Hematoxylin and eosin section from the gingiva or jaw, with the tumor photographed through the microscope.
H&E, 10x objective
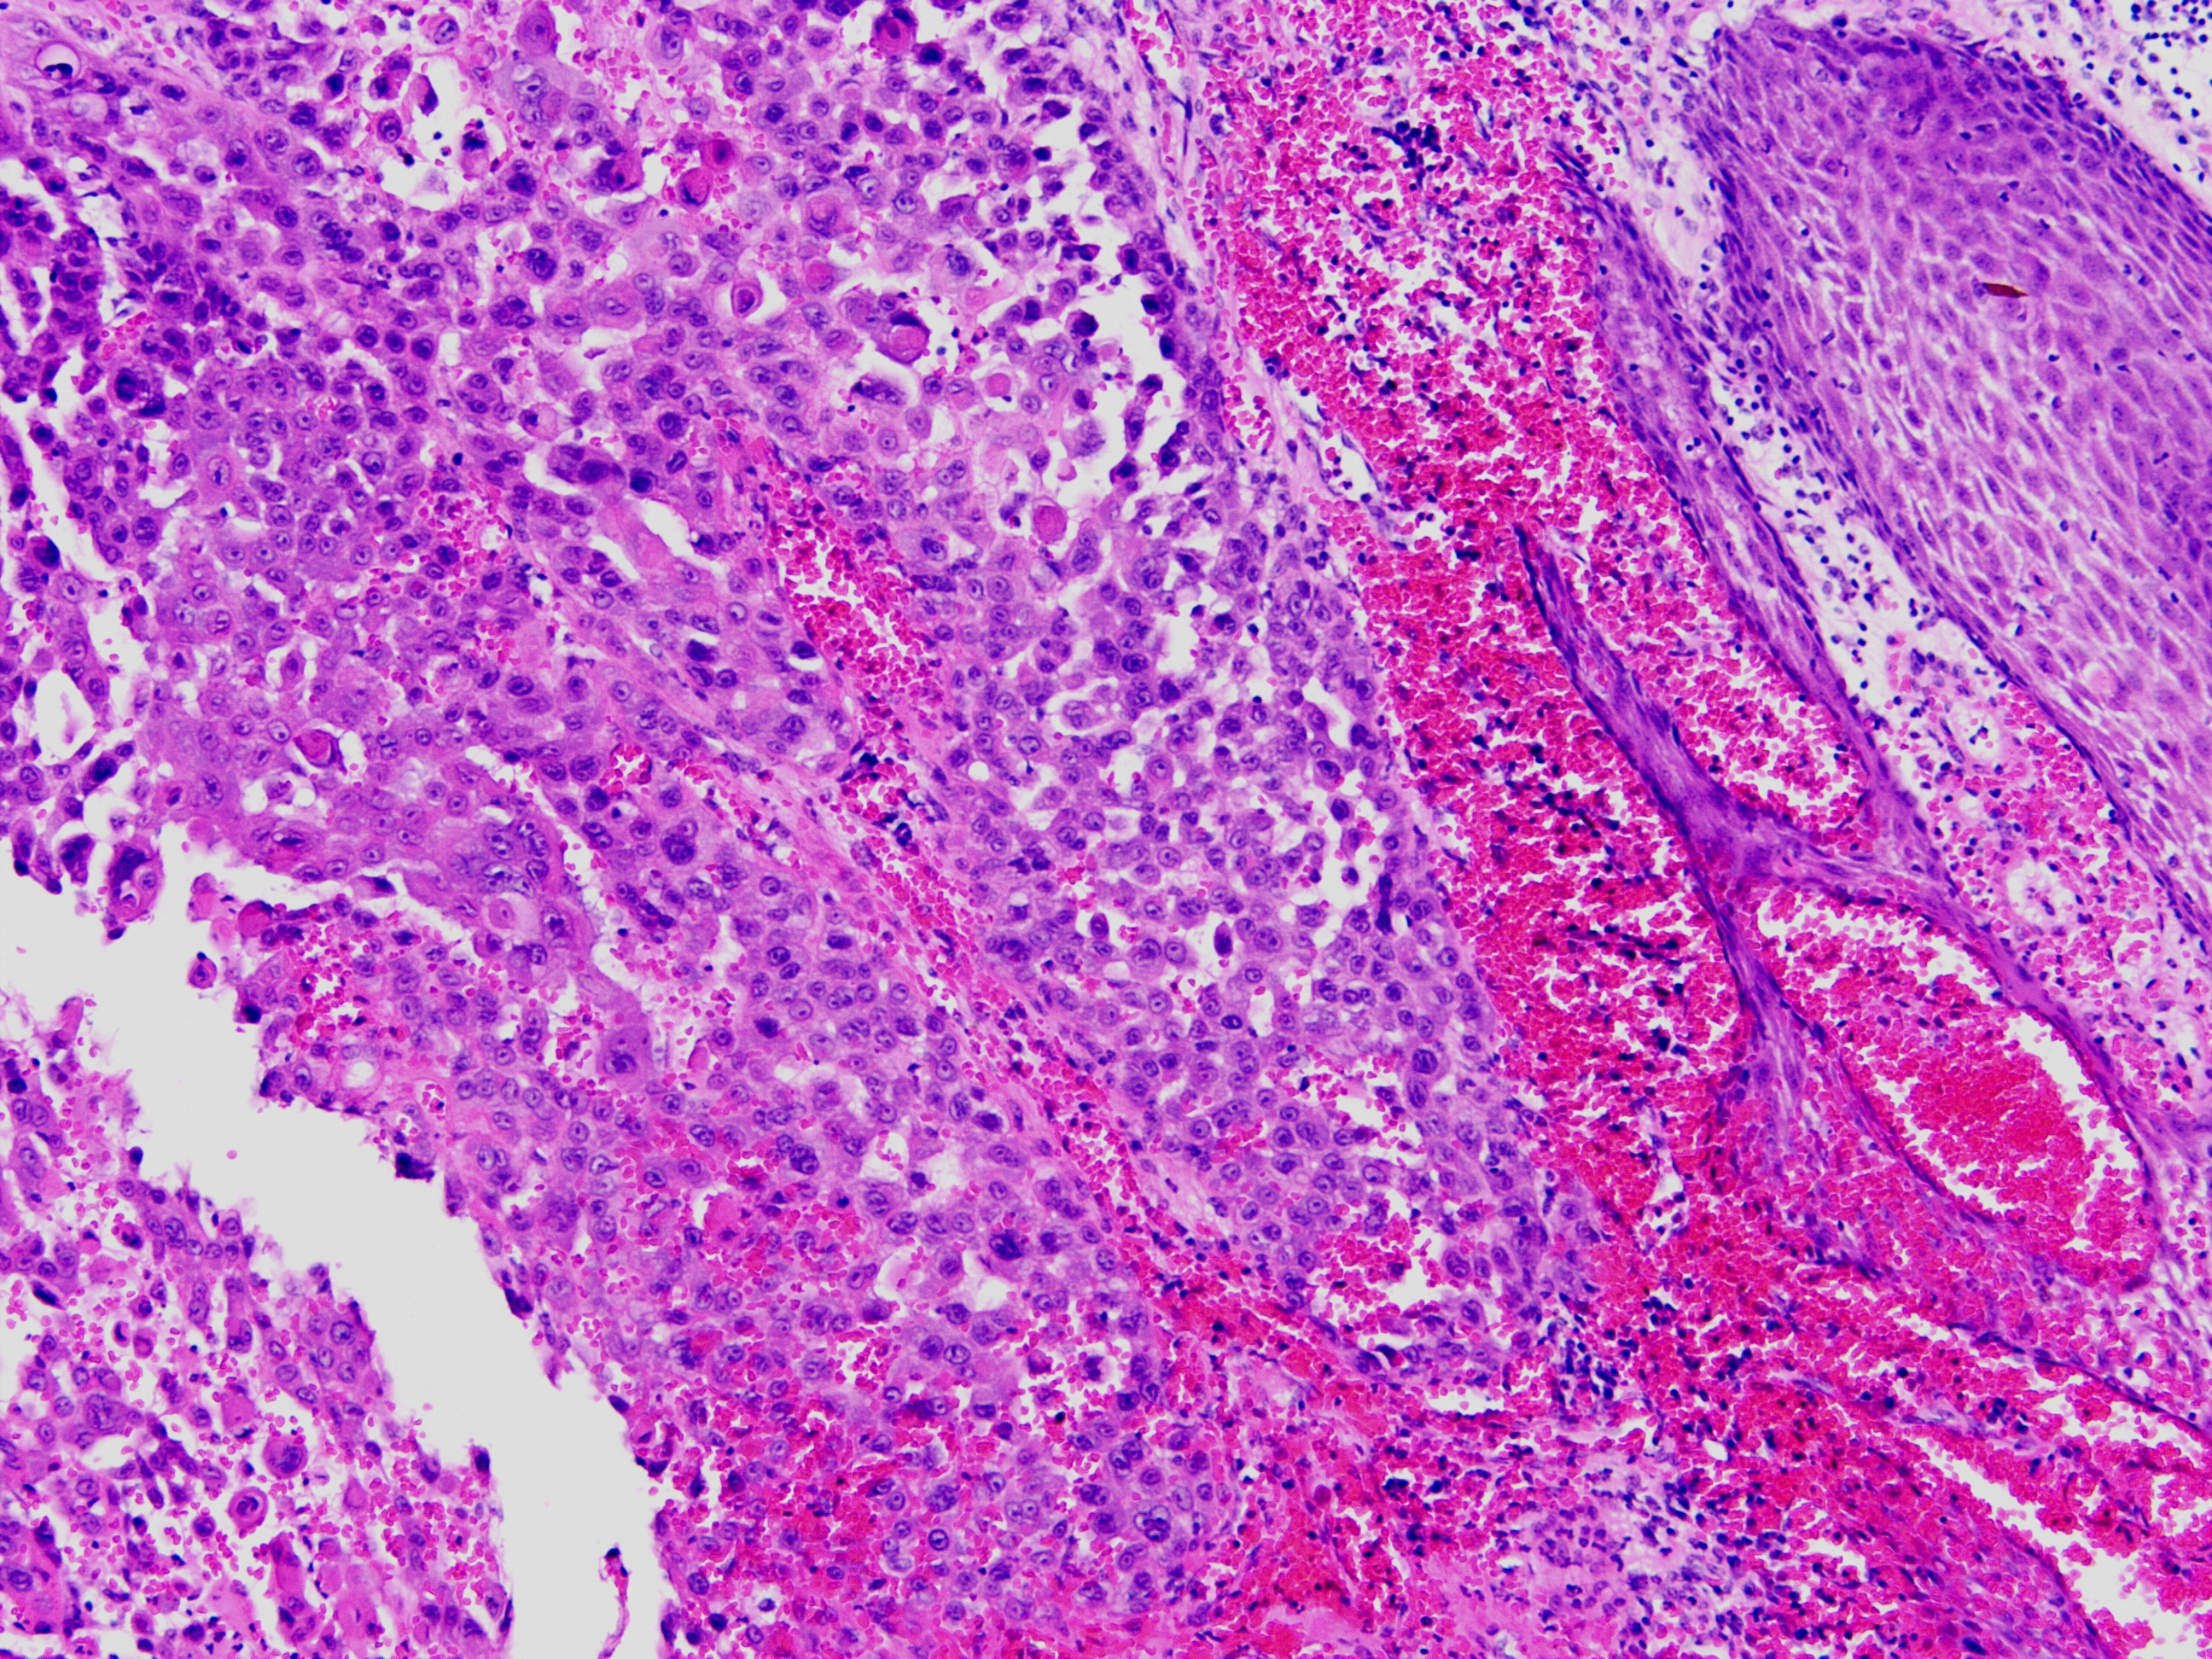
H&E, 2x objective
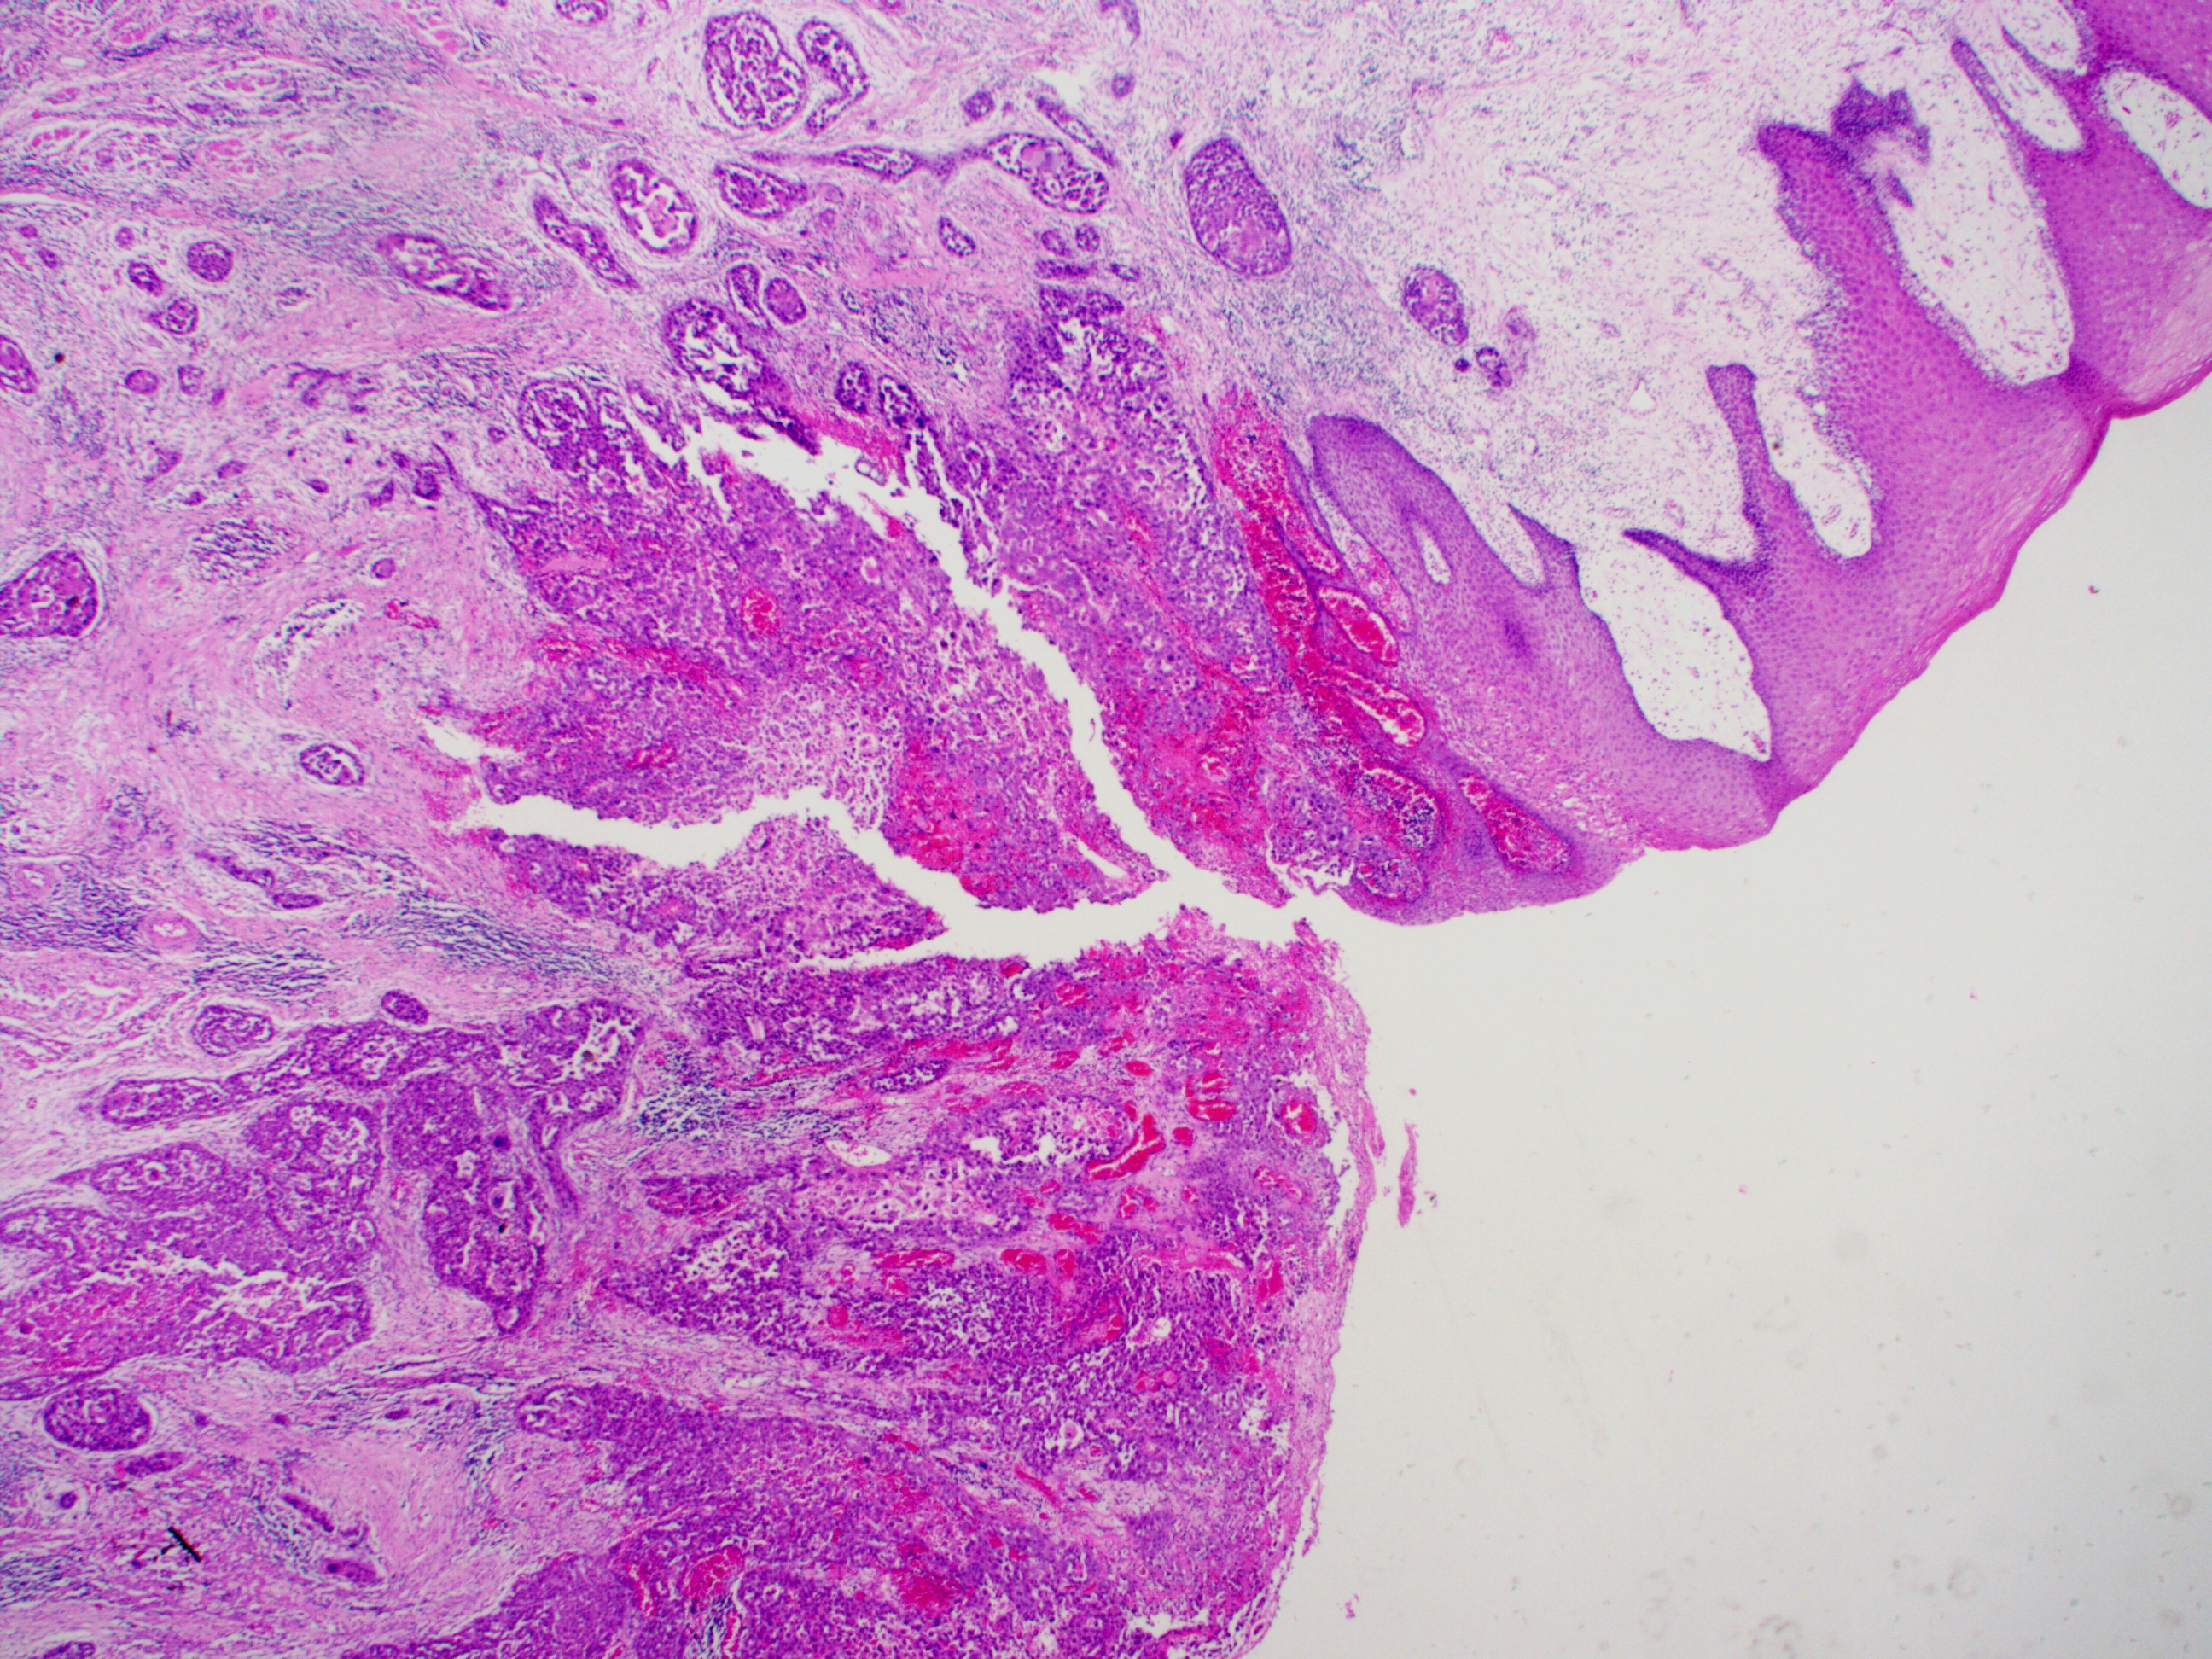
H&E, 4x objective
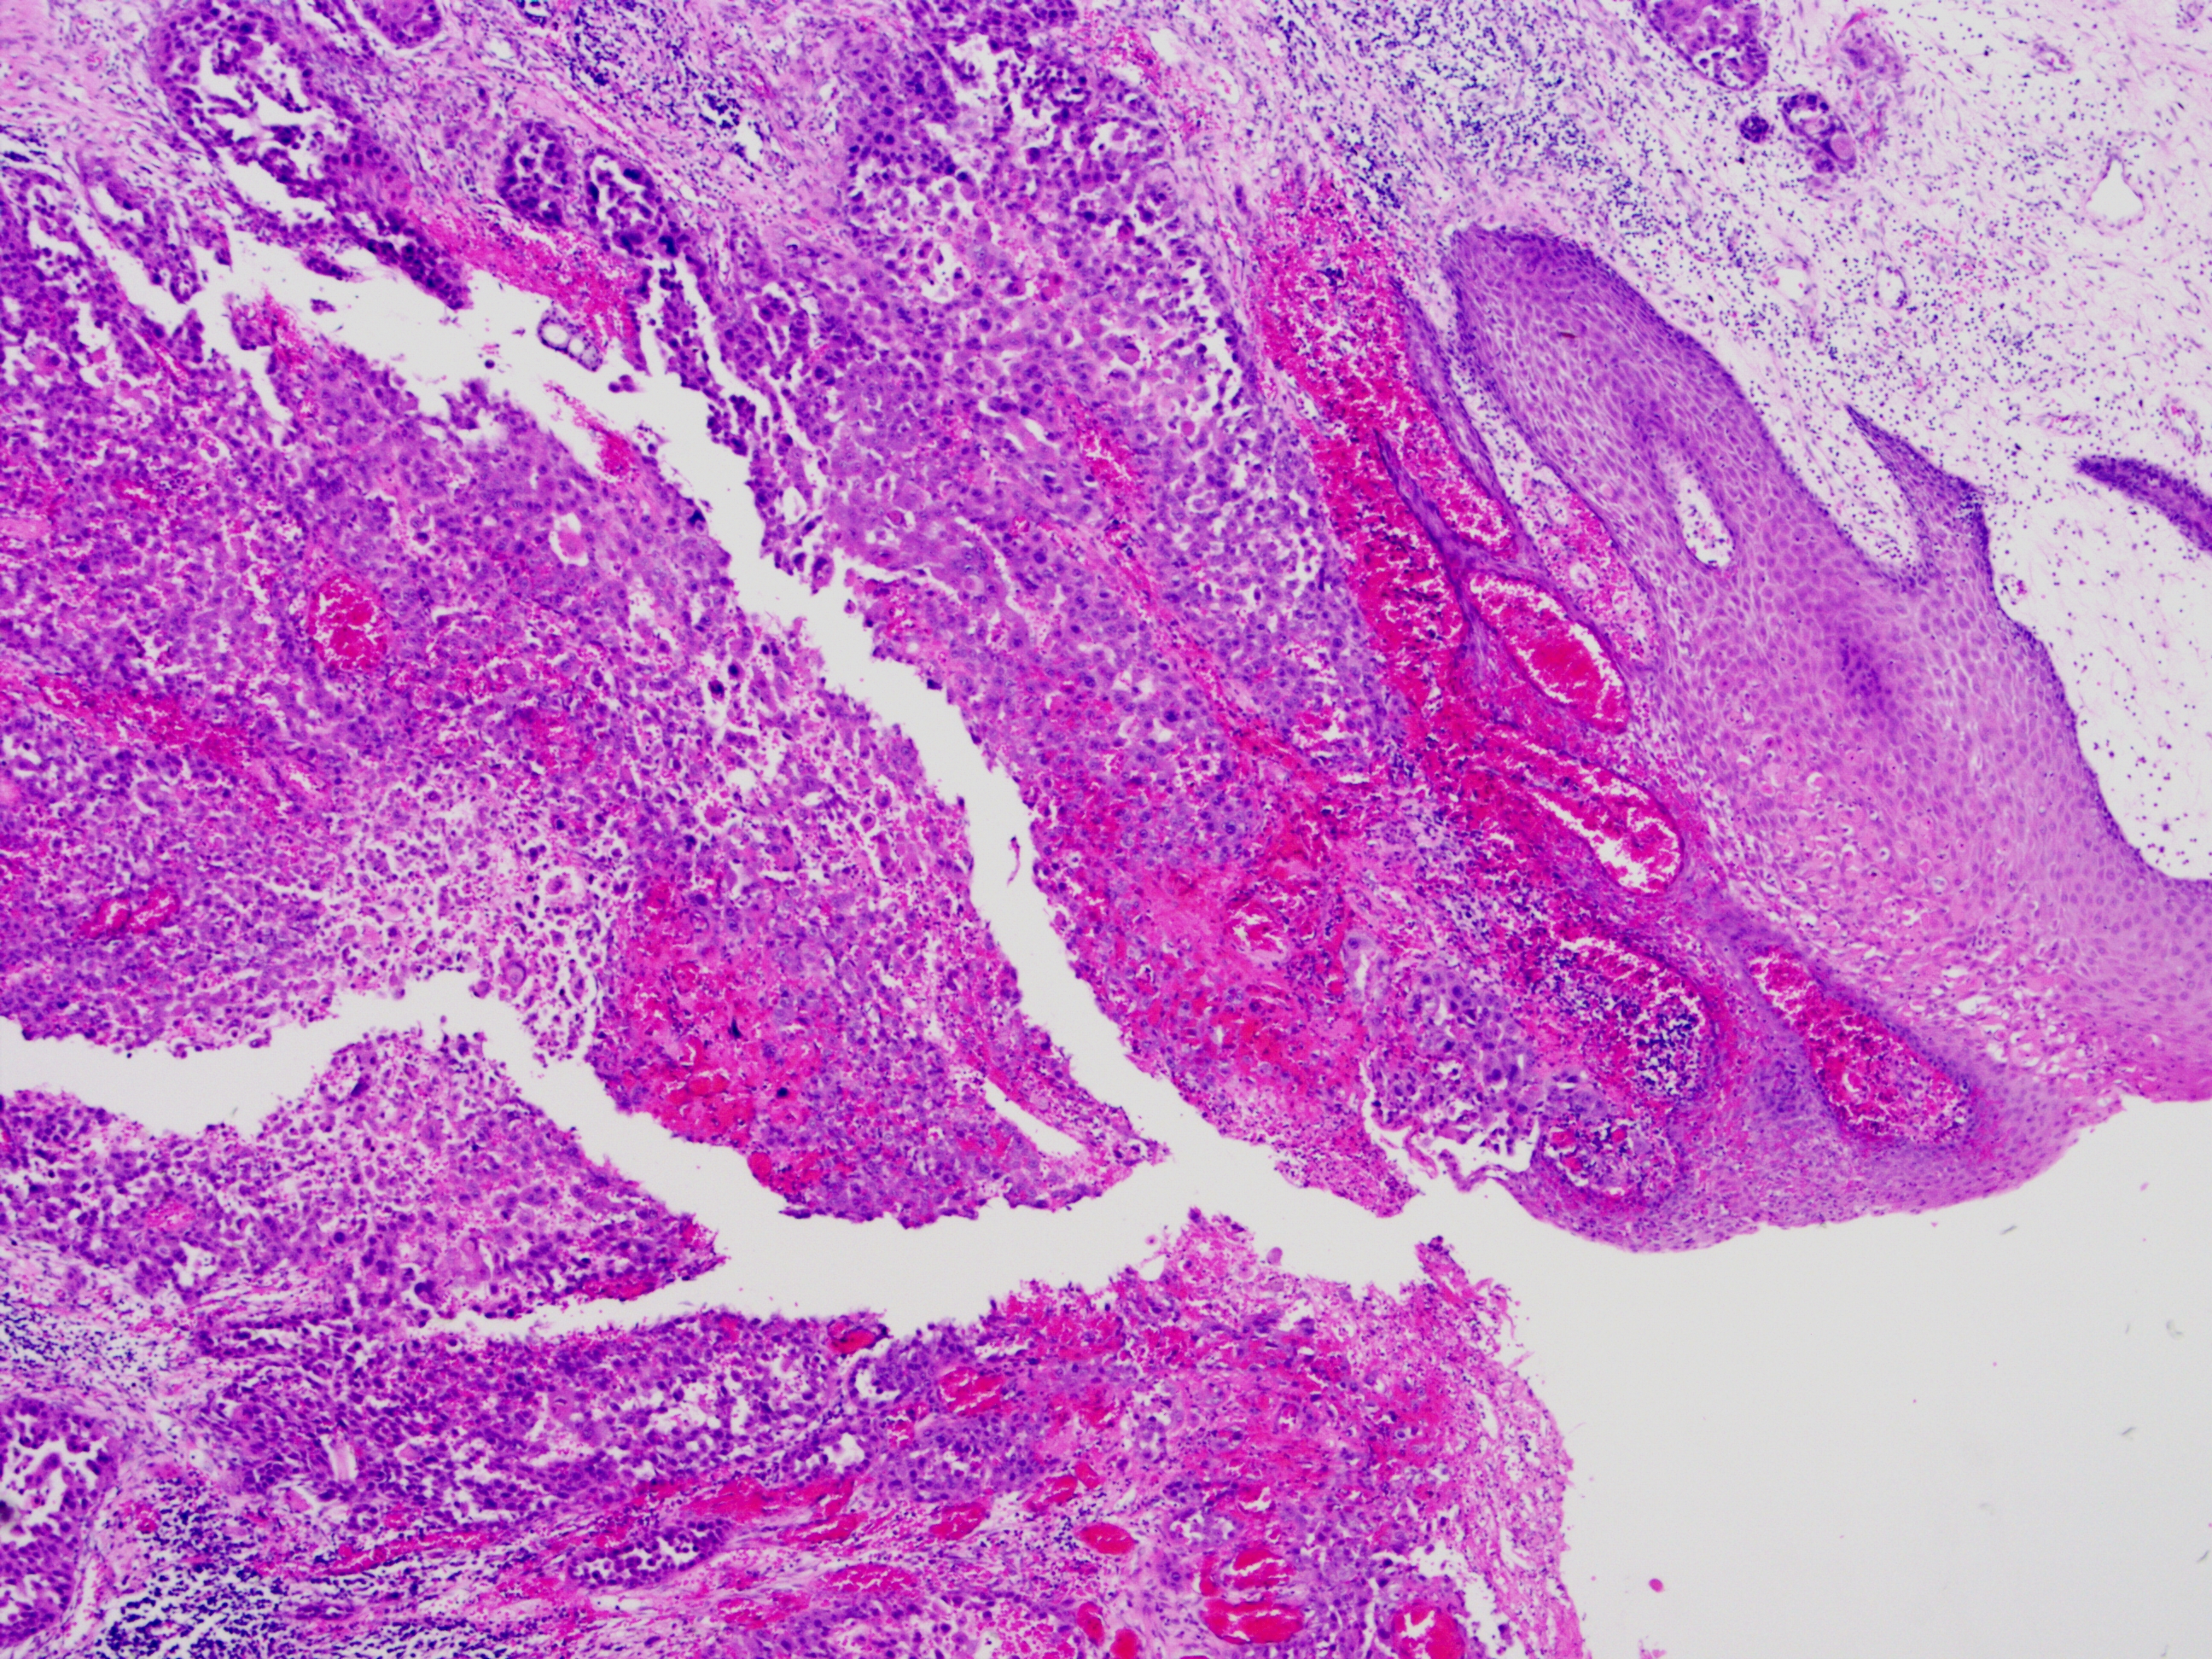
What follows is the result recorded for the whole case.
Diagnosis: squamous cell carcinoma
Differentiation: poorly differentiated